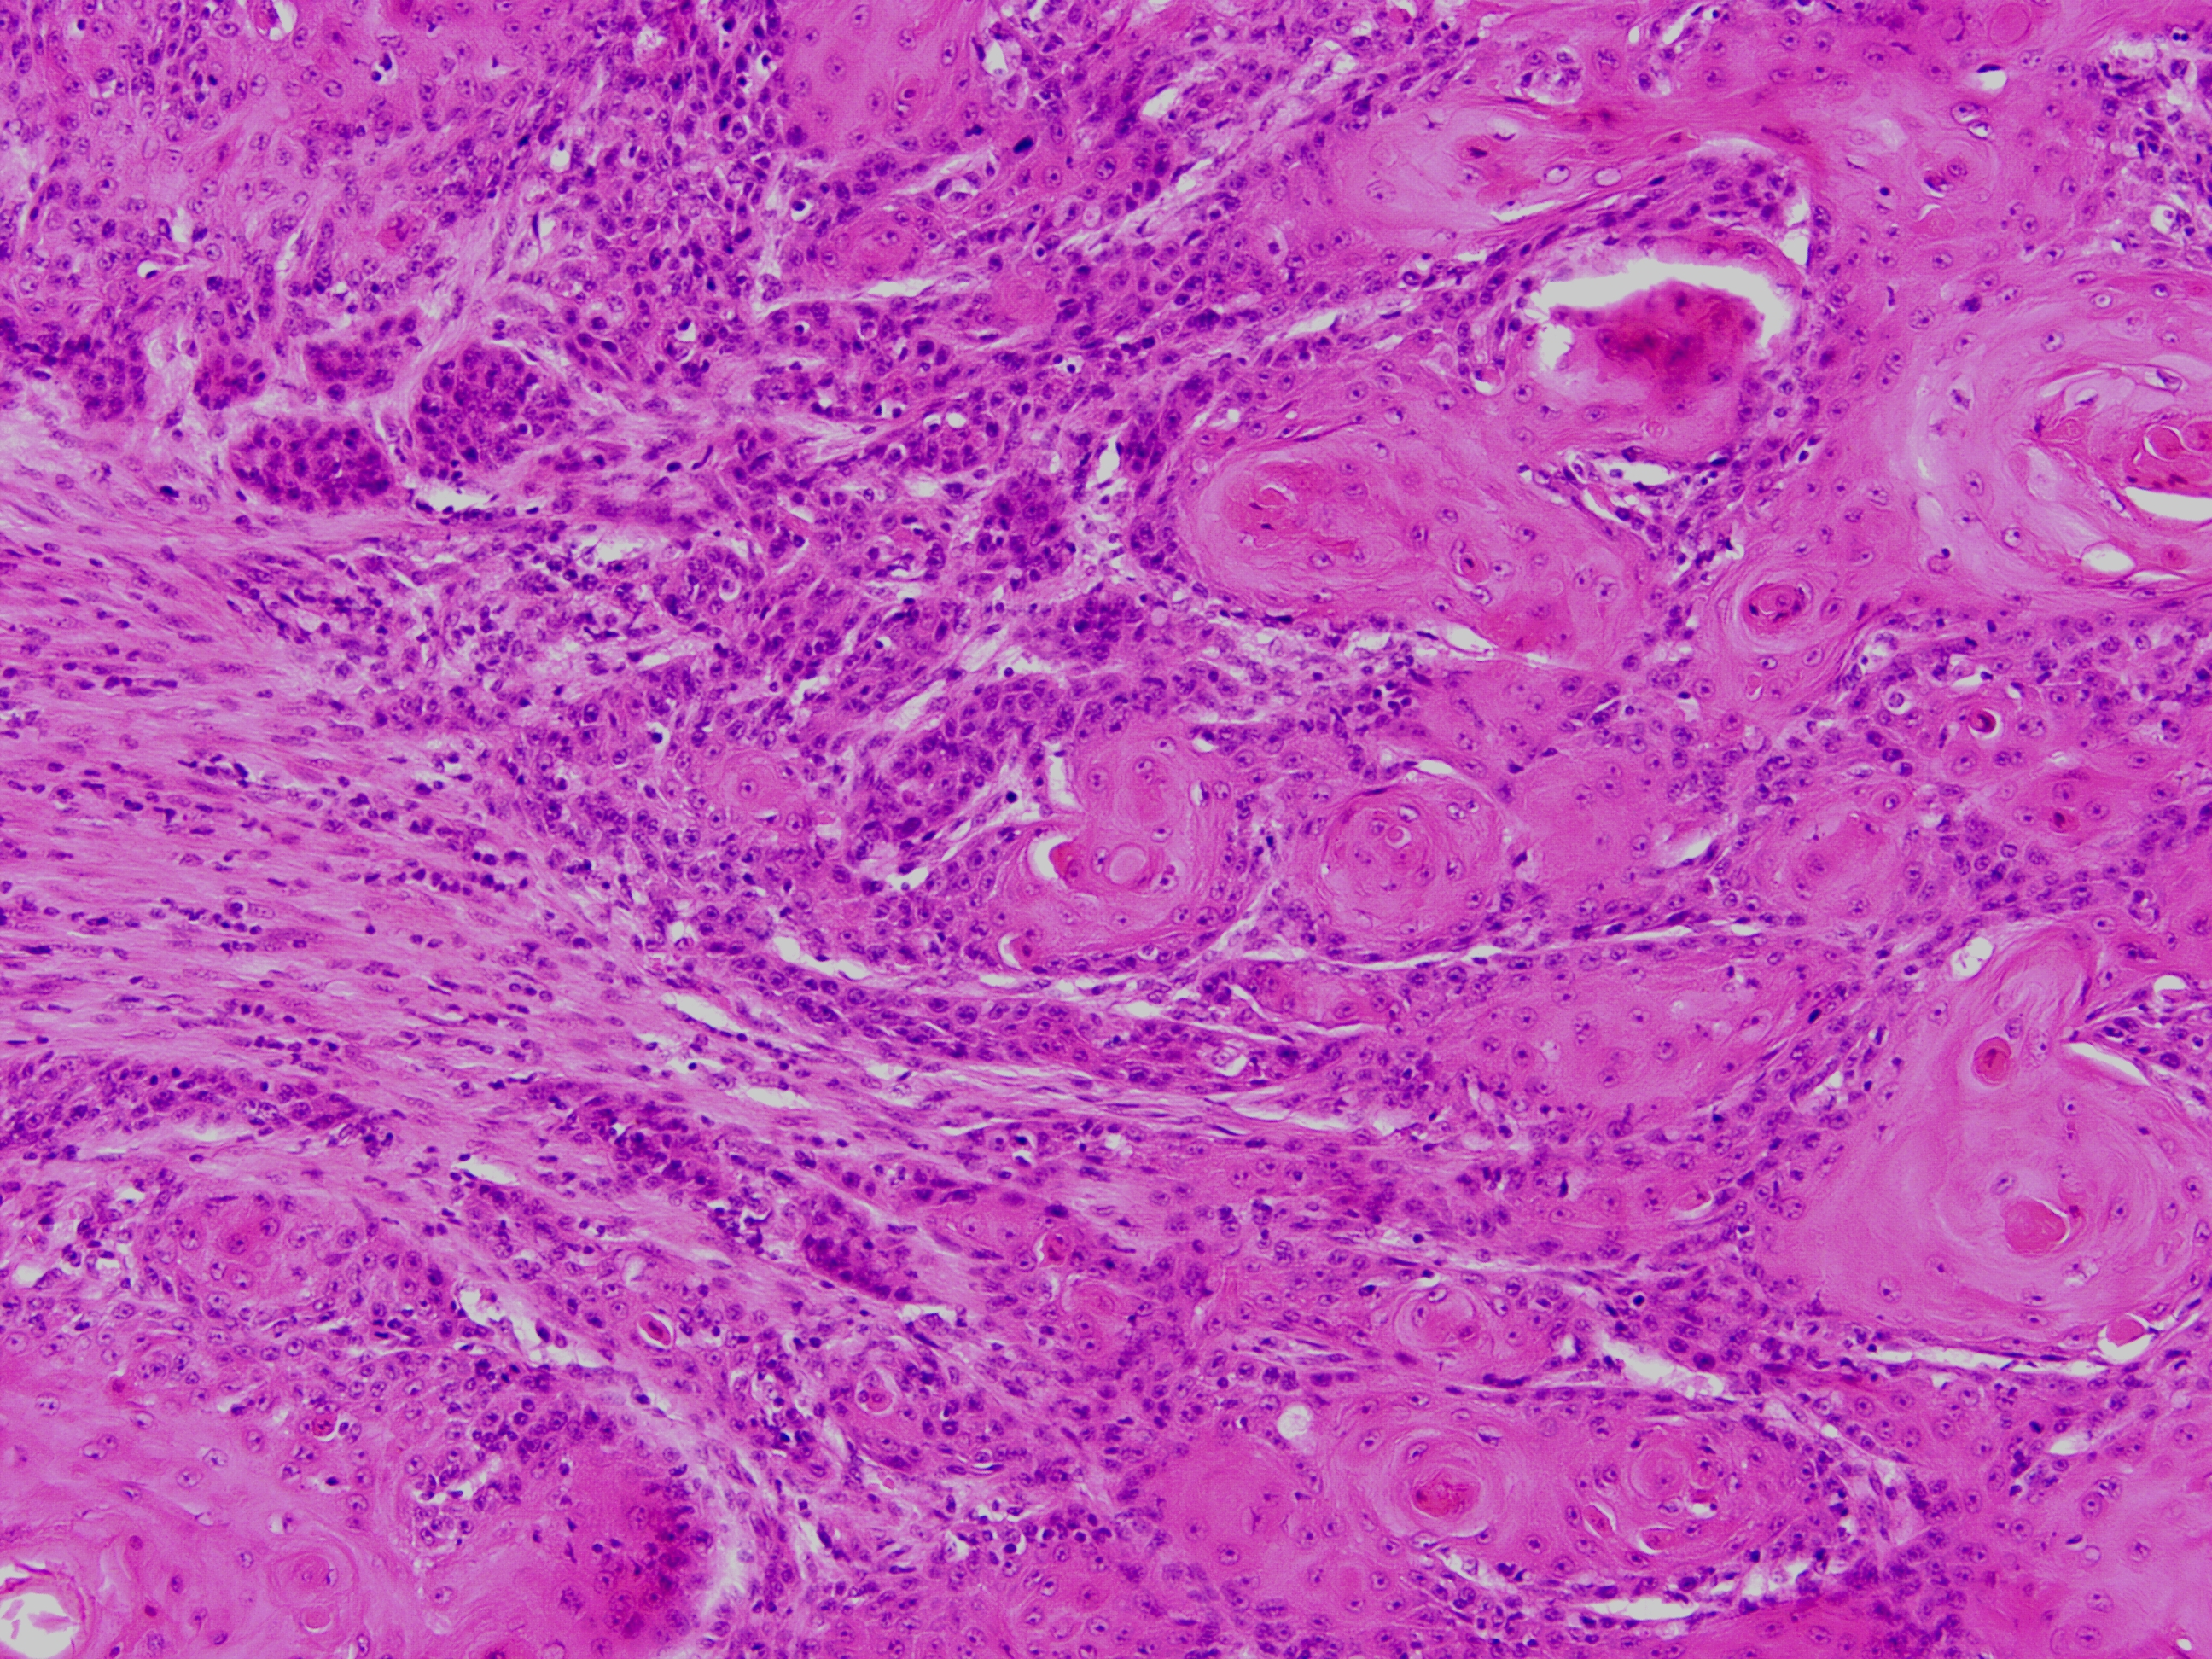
Figure 1. H&E, 10x objective.
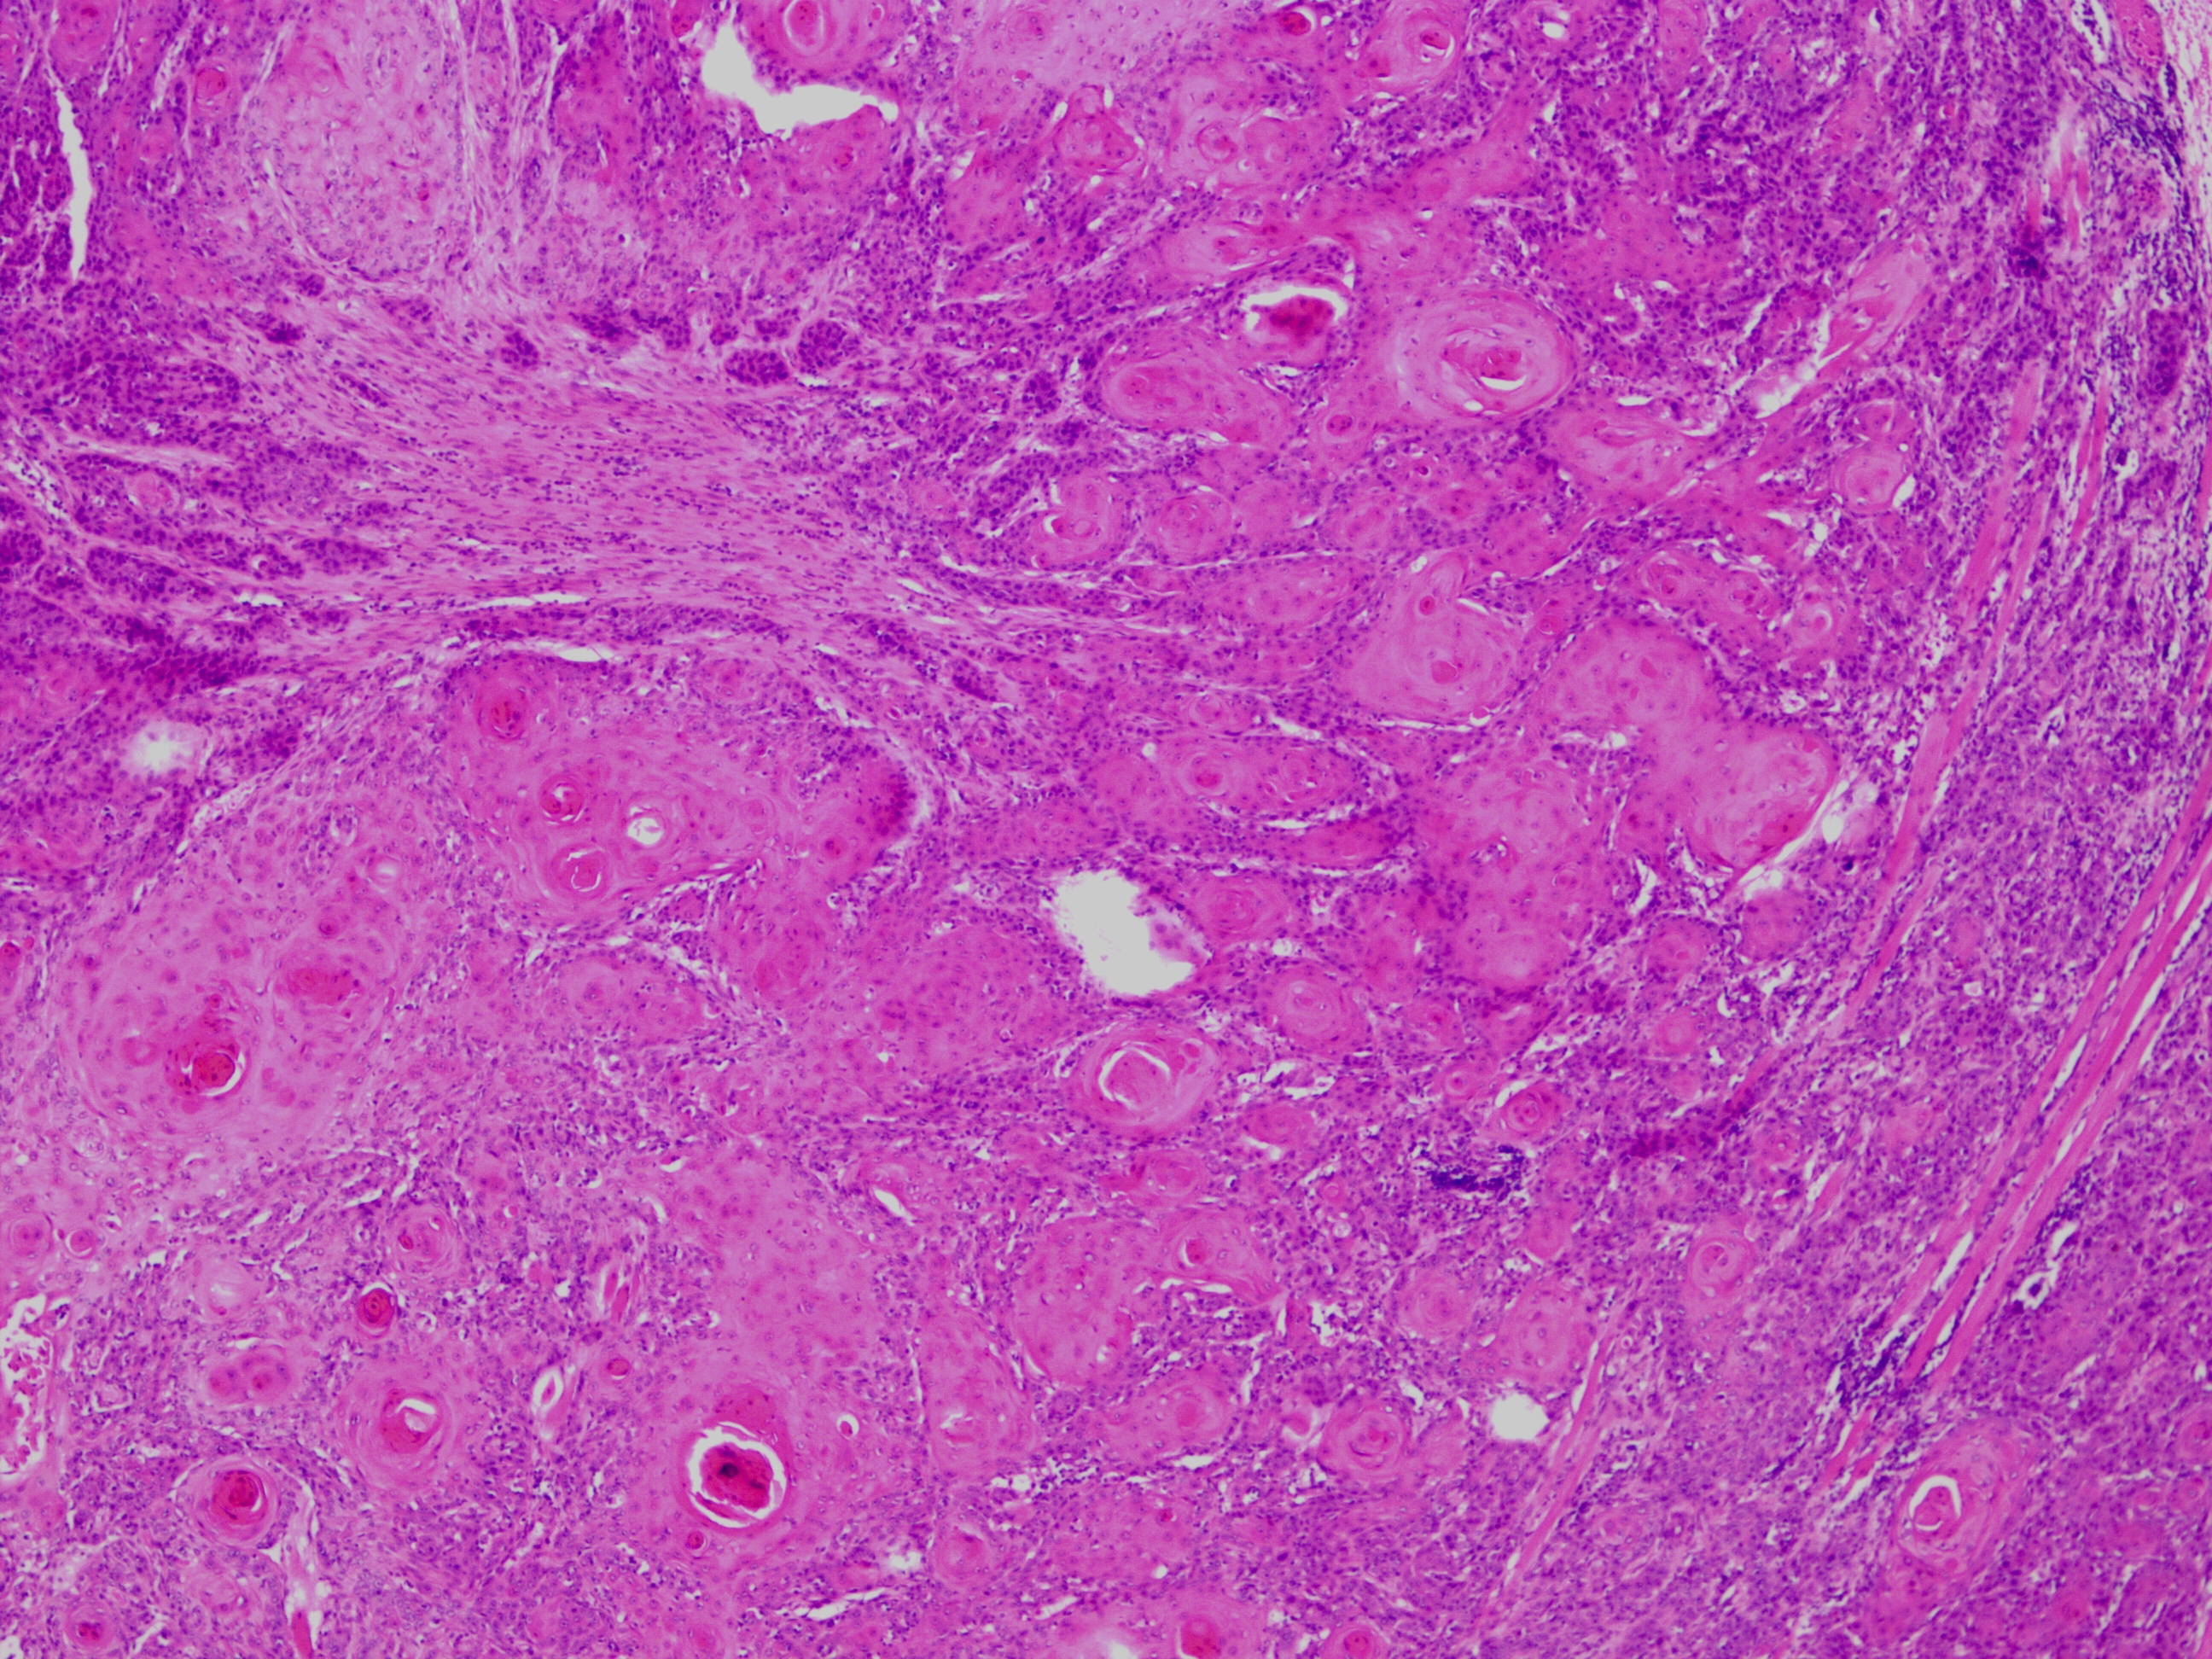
Figure 2. H&E, 4x objective.
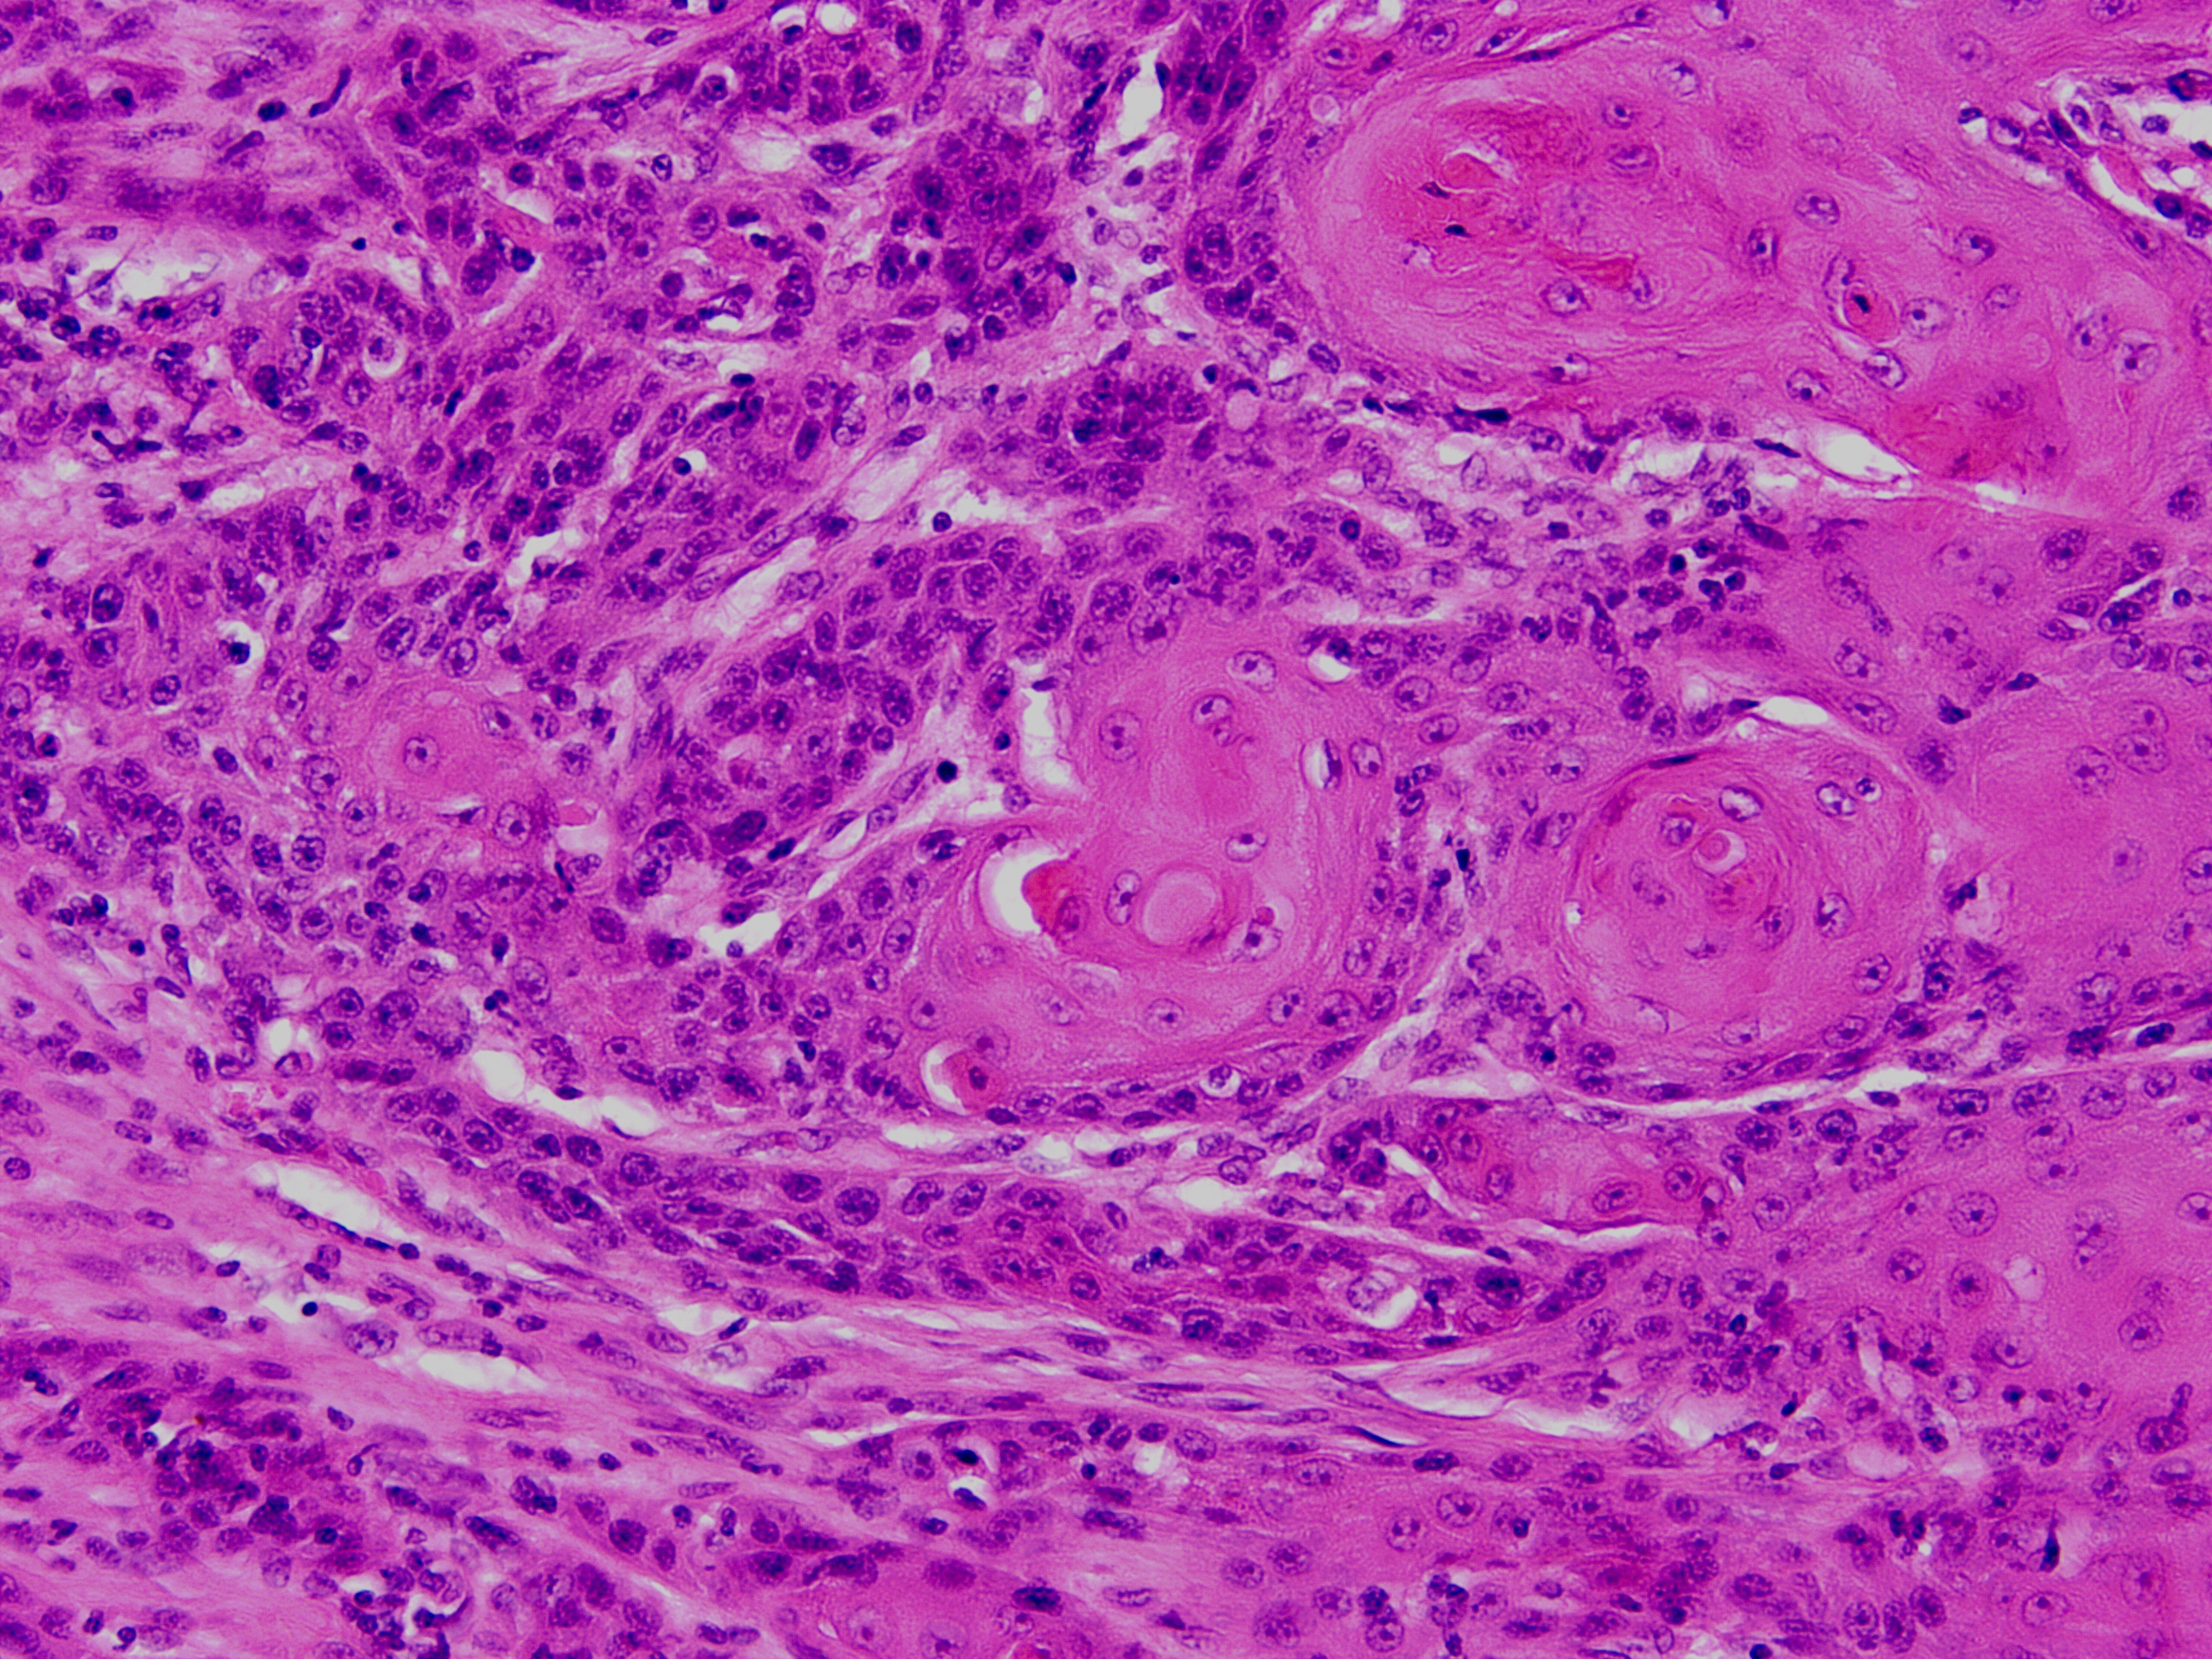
Figure 3. H&E, 20x objective.
Histology of a lesion of the floor of the mouth (H&E). The pathologist photographed the central part of the tumor.
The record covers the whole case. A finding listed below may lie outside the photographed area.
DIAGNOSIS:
Moderately differentiated squamous cell carcinoma of the floor of the mouth.
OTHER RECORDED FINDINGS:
The record also documents vascular invasion and metastasis to head and neck lymph nodes. The record shows no perineural invasion. The record gives the resection margin as negative.